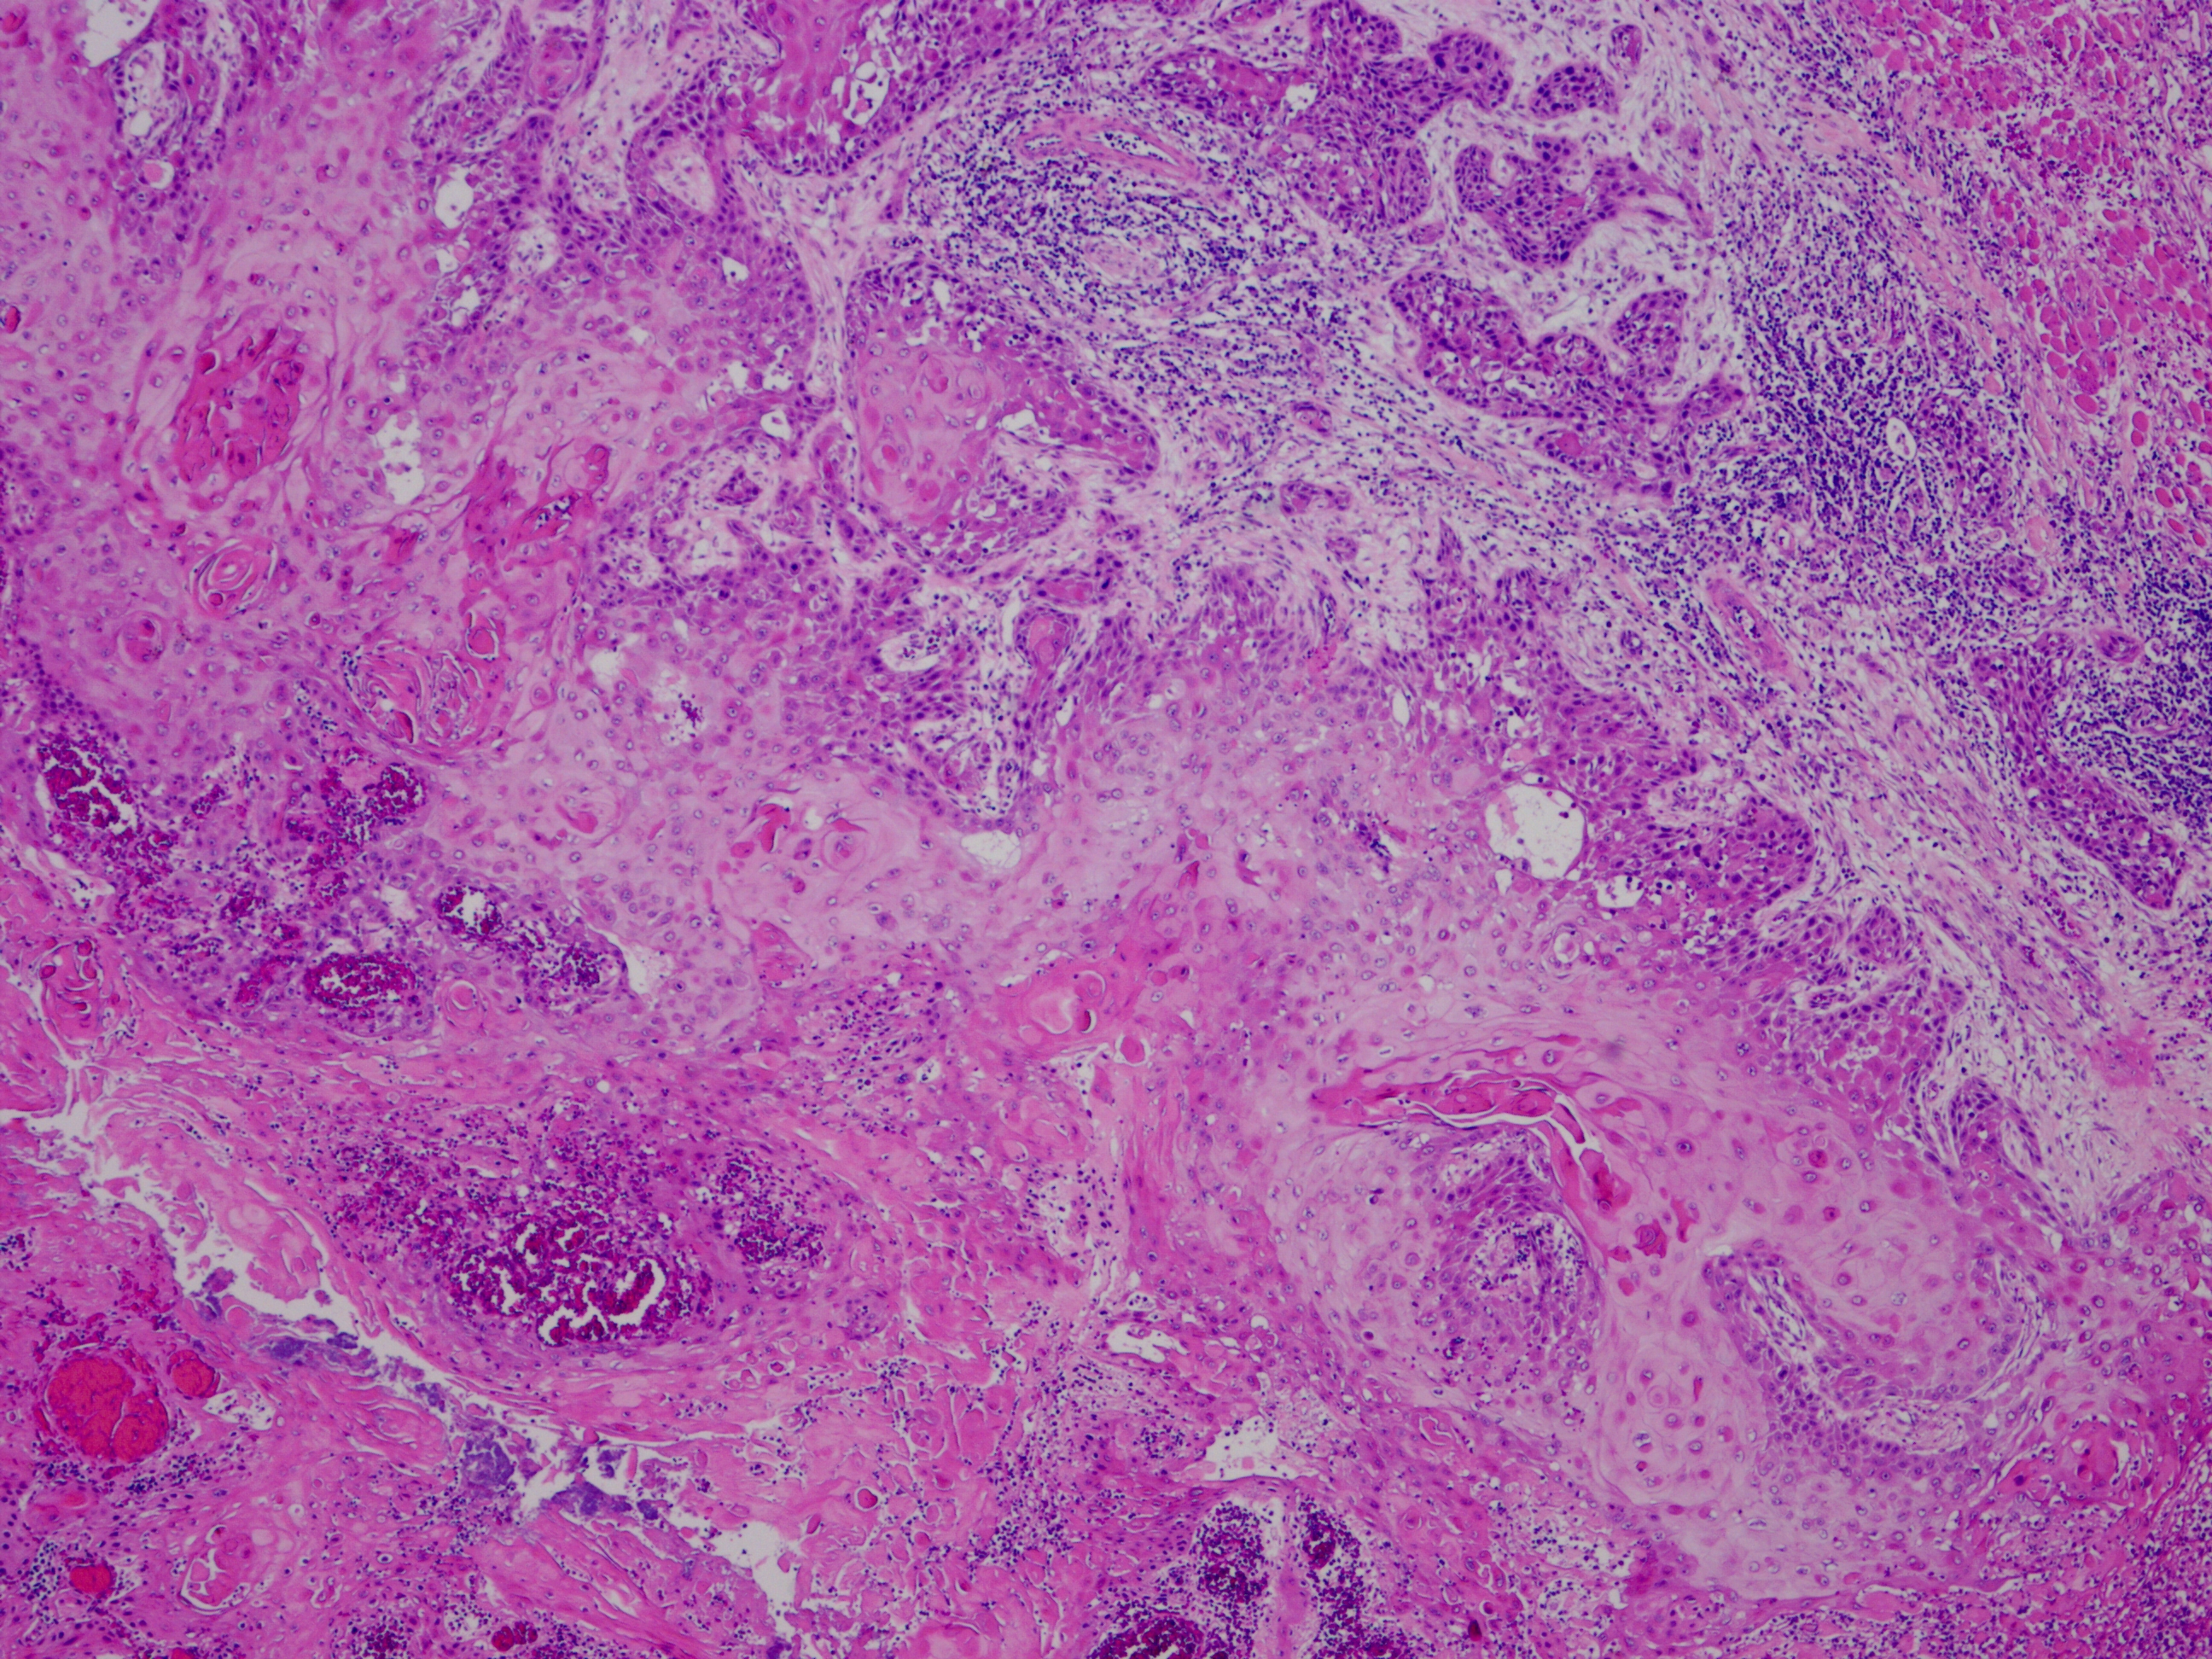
Image 1: H&E stain, total magnification 40×.
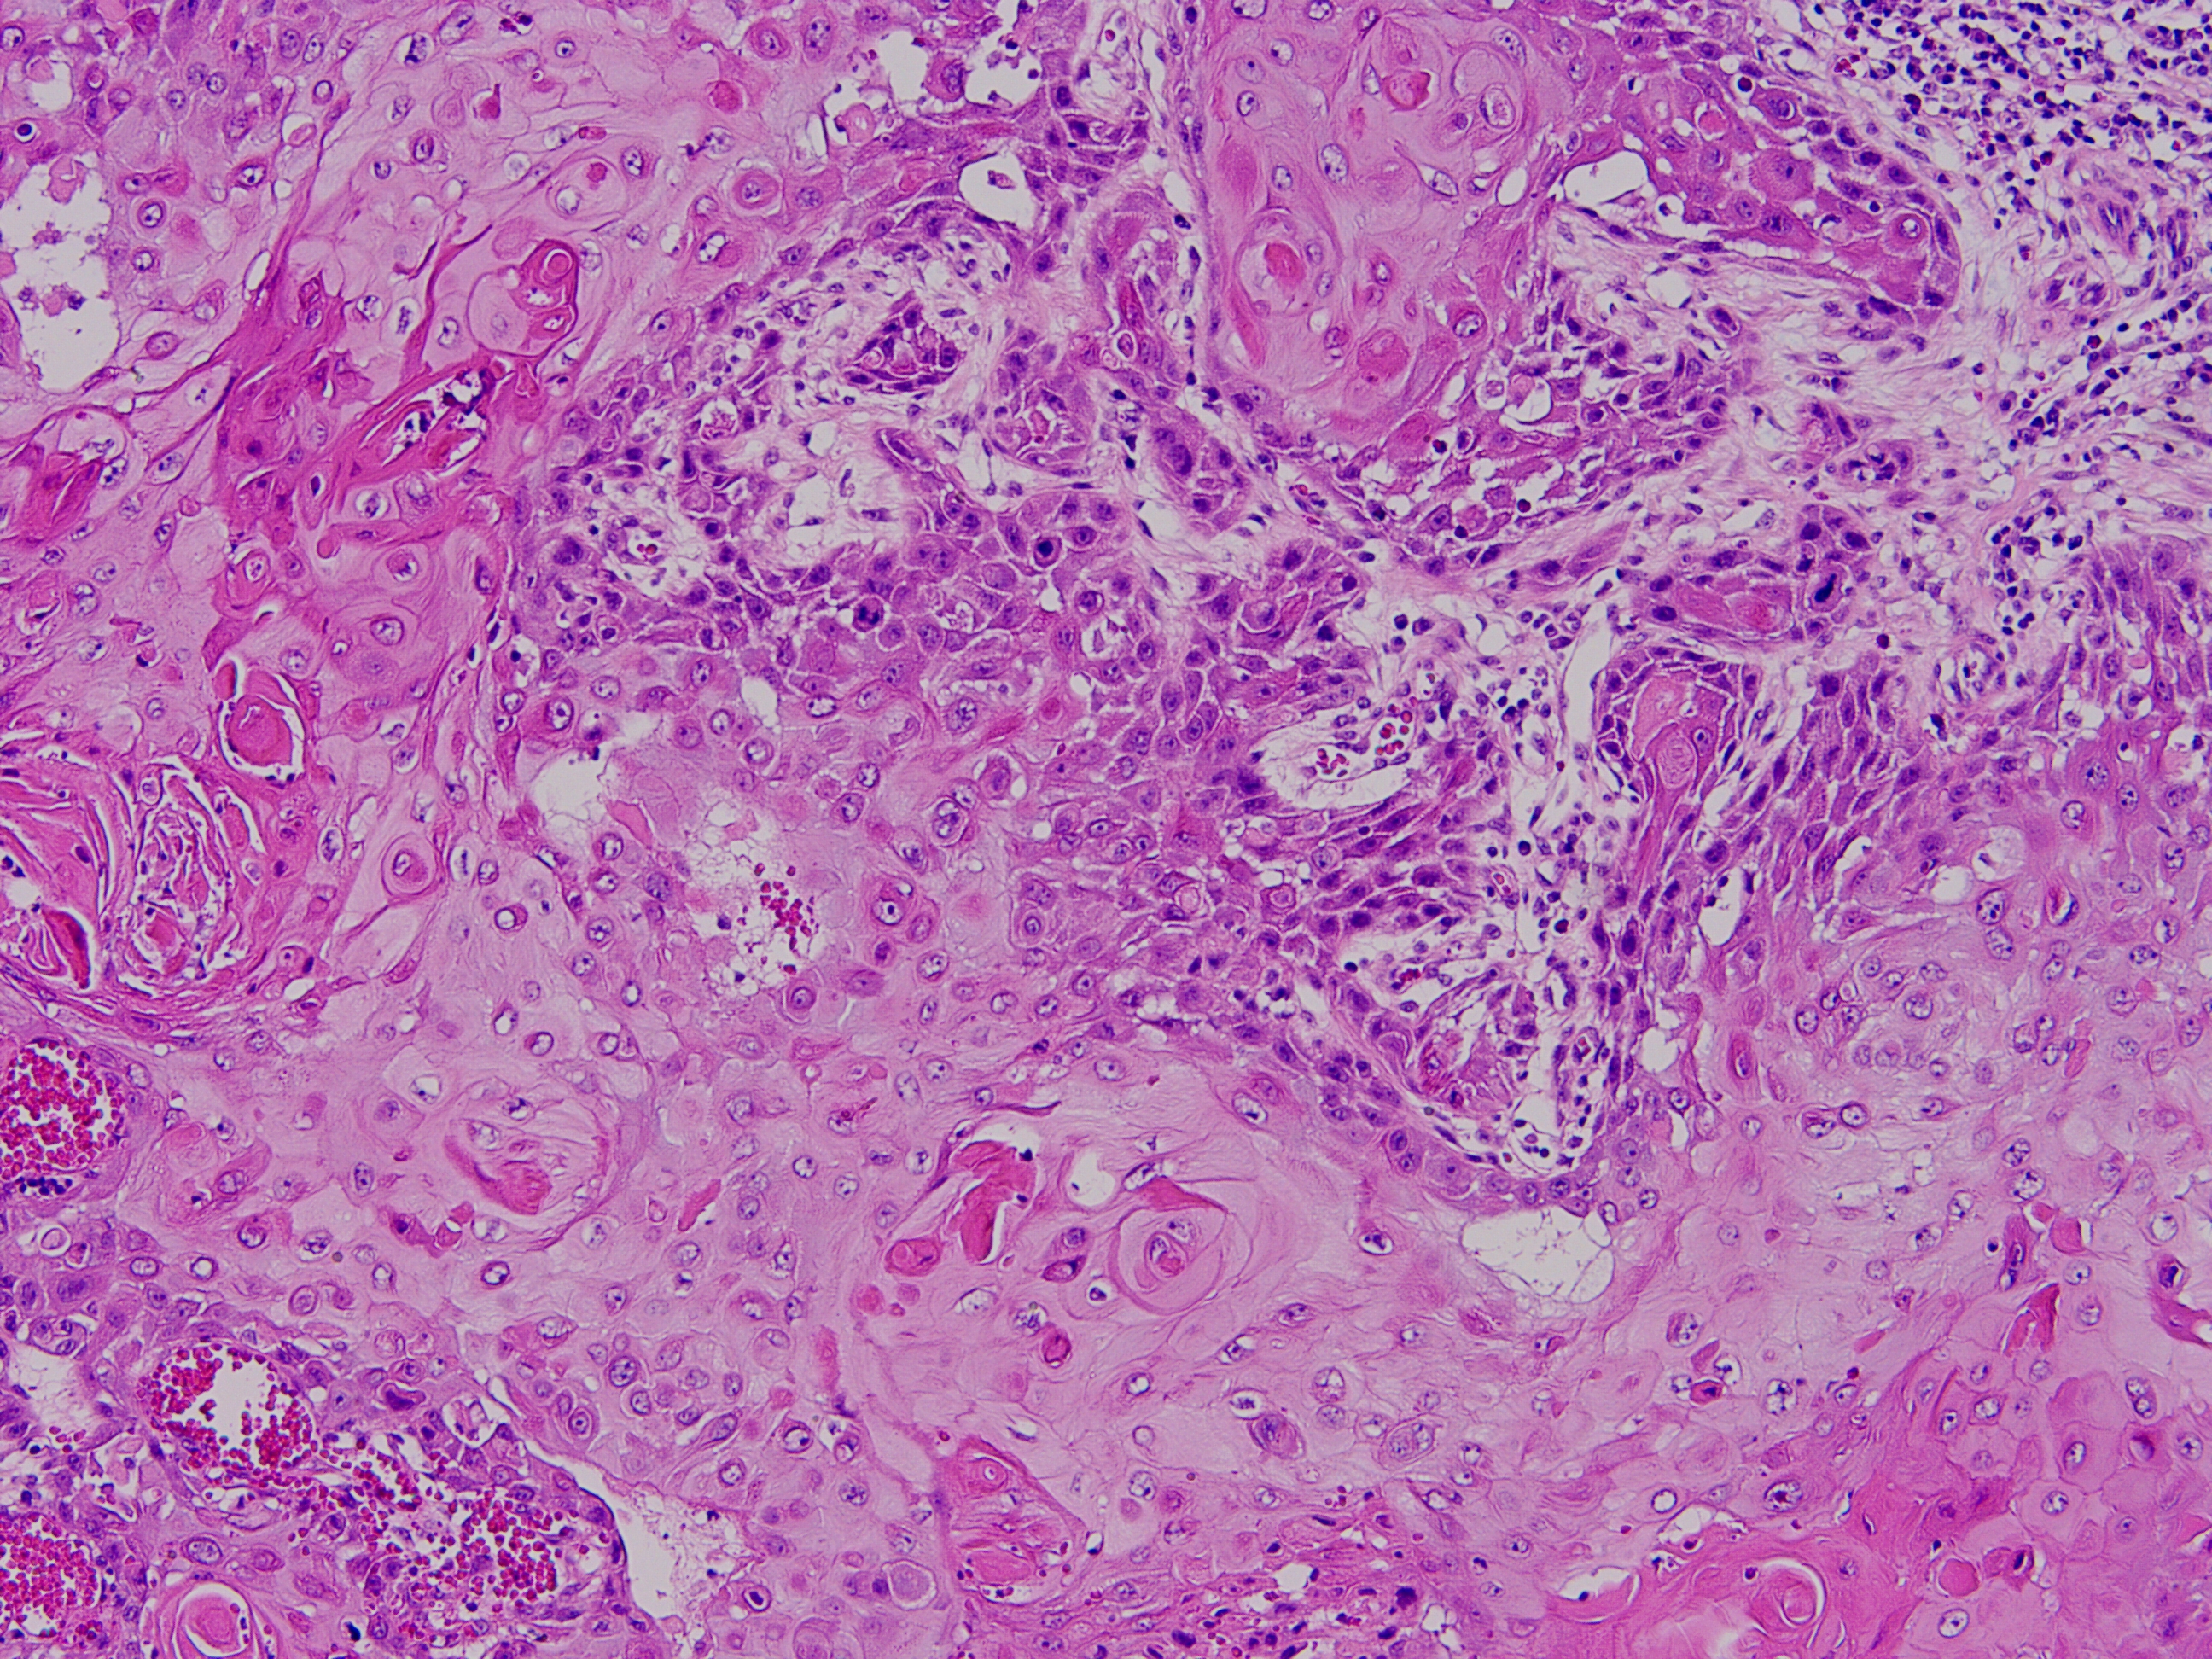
Image 2: H&E stain, total magnification 100×.
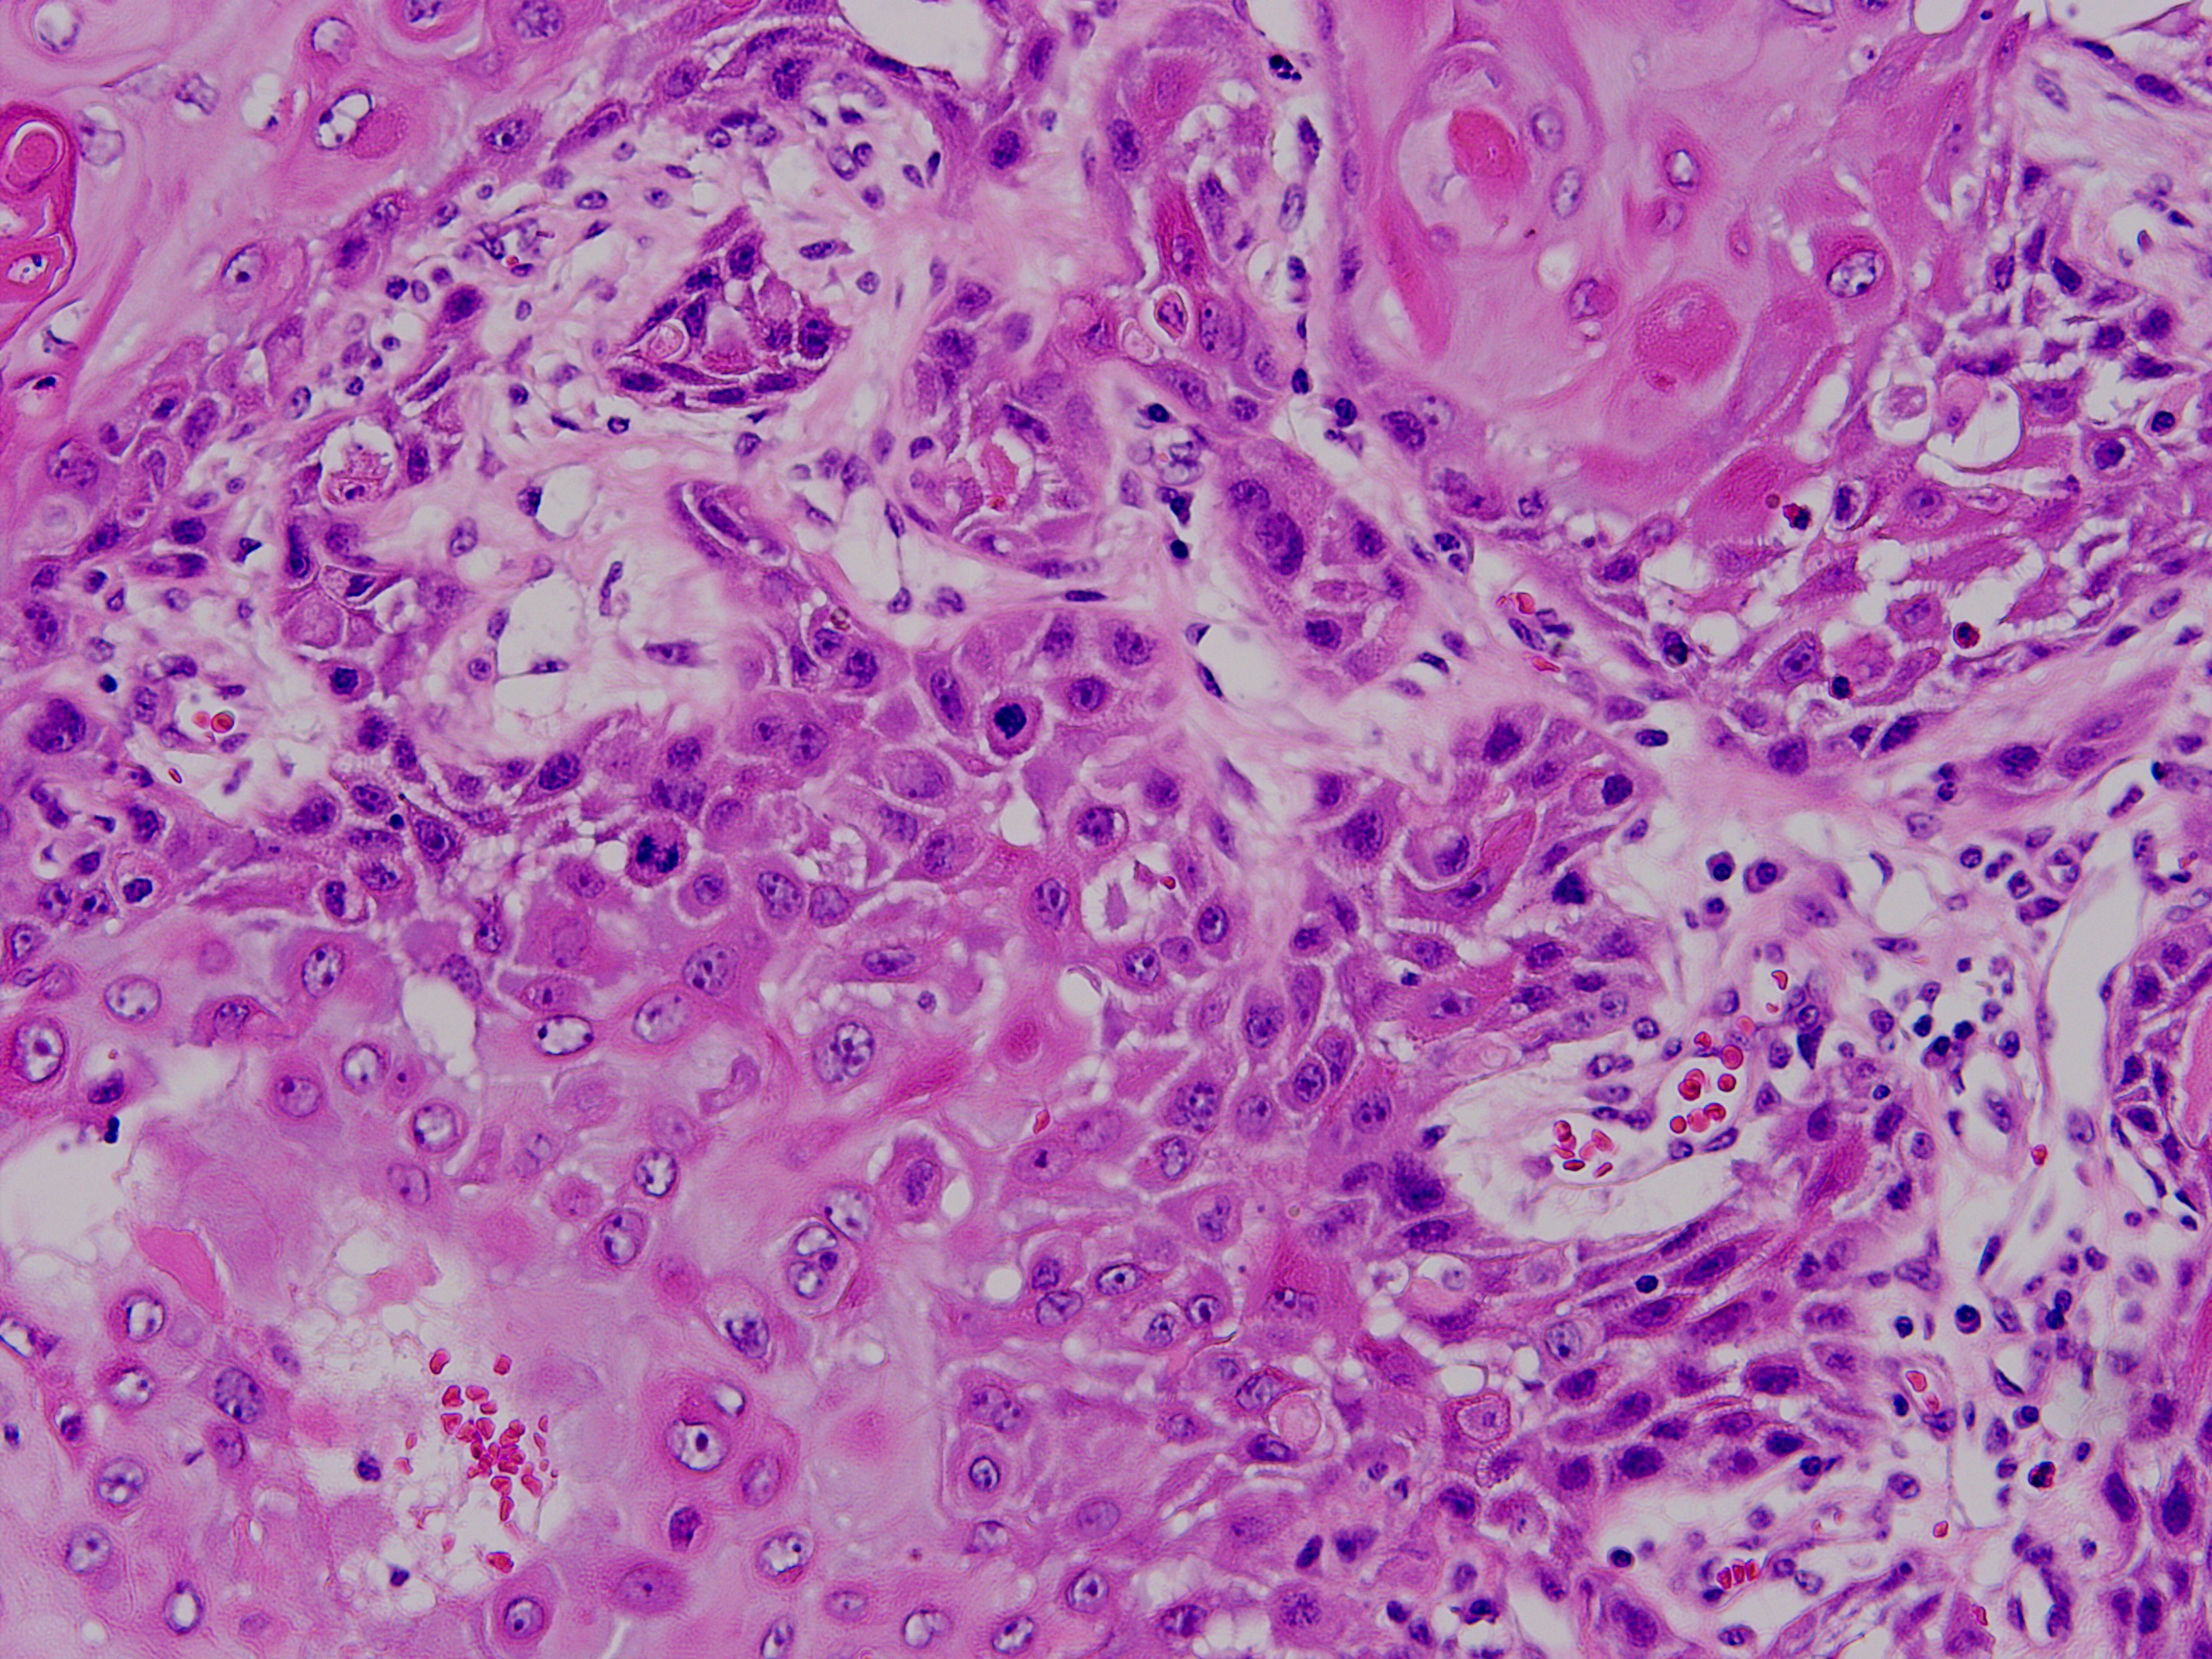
Image 3: H&E stain, total magnification 200×.
Hematoxylin and eosin section from the tongue, with the central part of the tumor photographed through the microscope.
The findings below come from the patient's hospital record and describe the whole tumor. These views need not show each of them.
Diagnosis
Moderately differentiated squamous cell carcinoma of the tongue.
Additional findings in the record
No evidence of intravascular tumor emboli, perineural invasion or lymph node metastasis is recorded. The record gives the resection margin as negative.